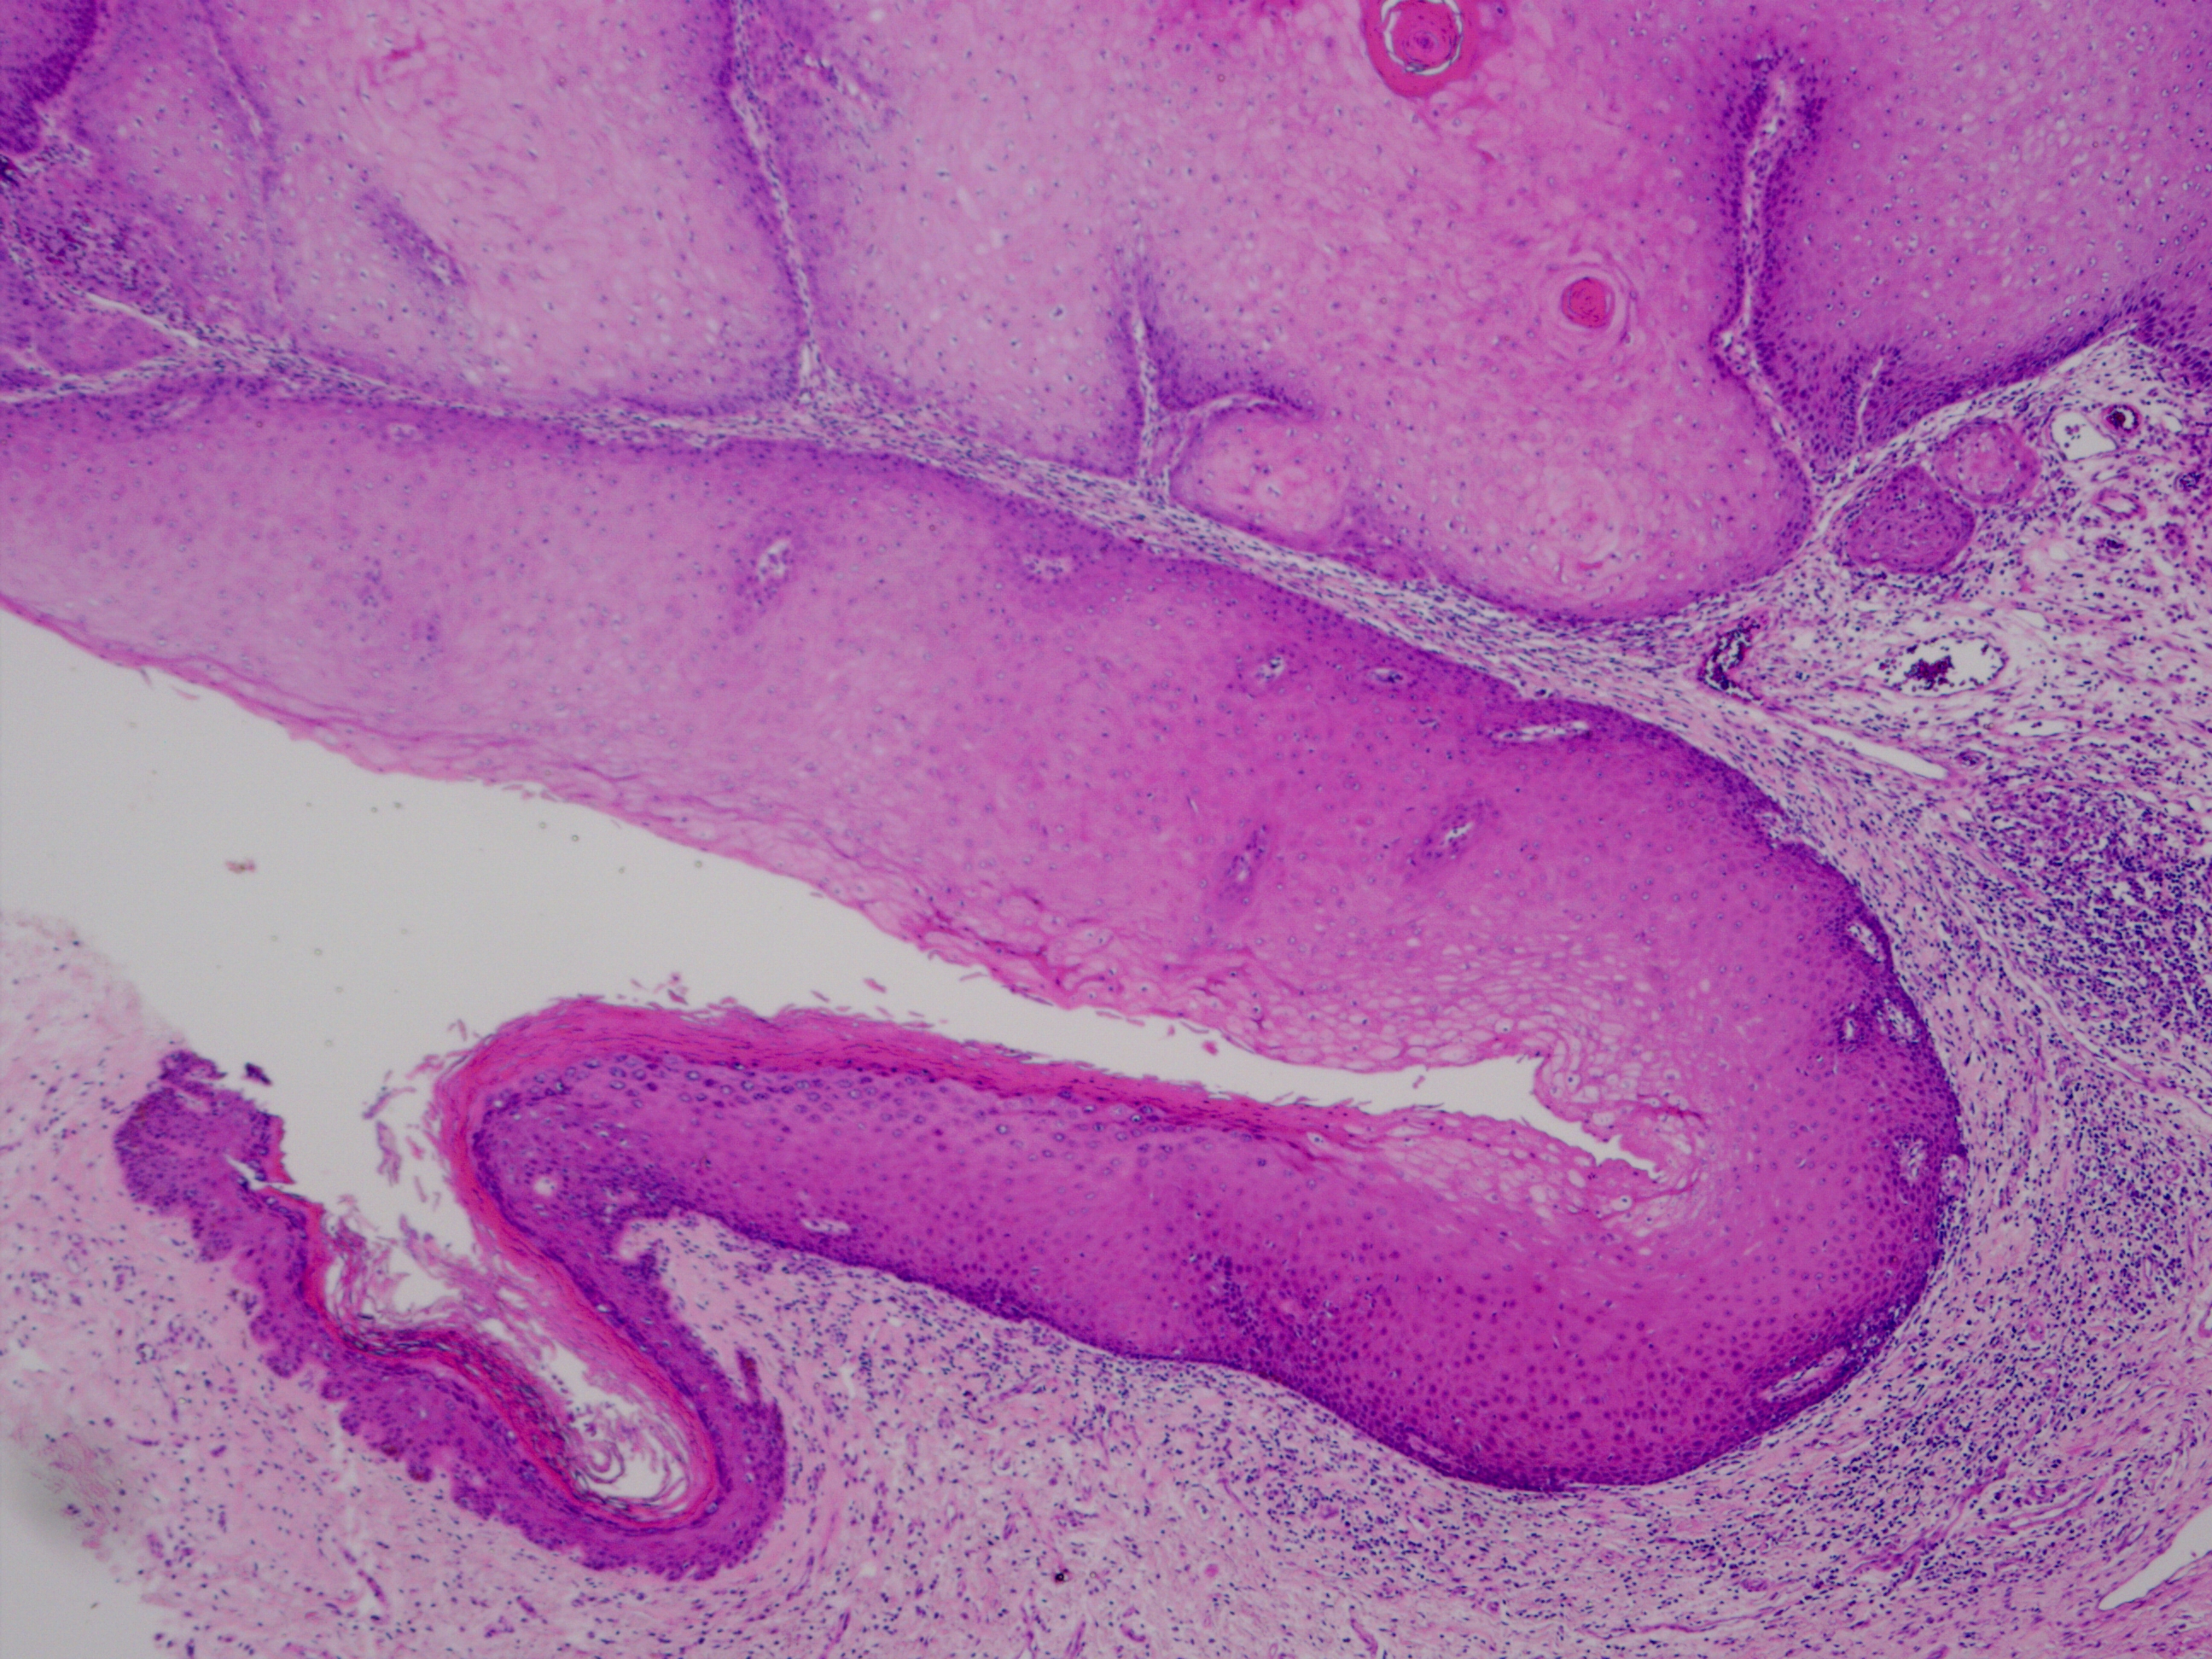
View 1: total magnification 40×.
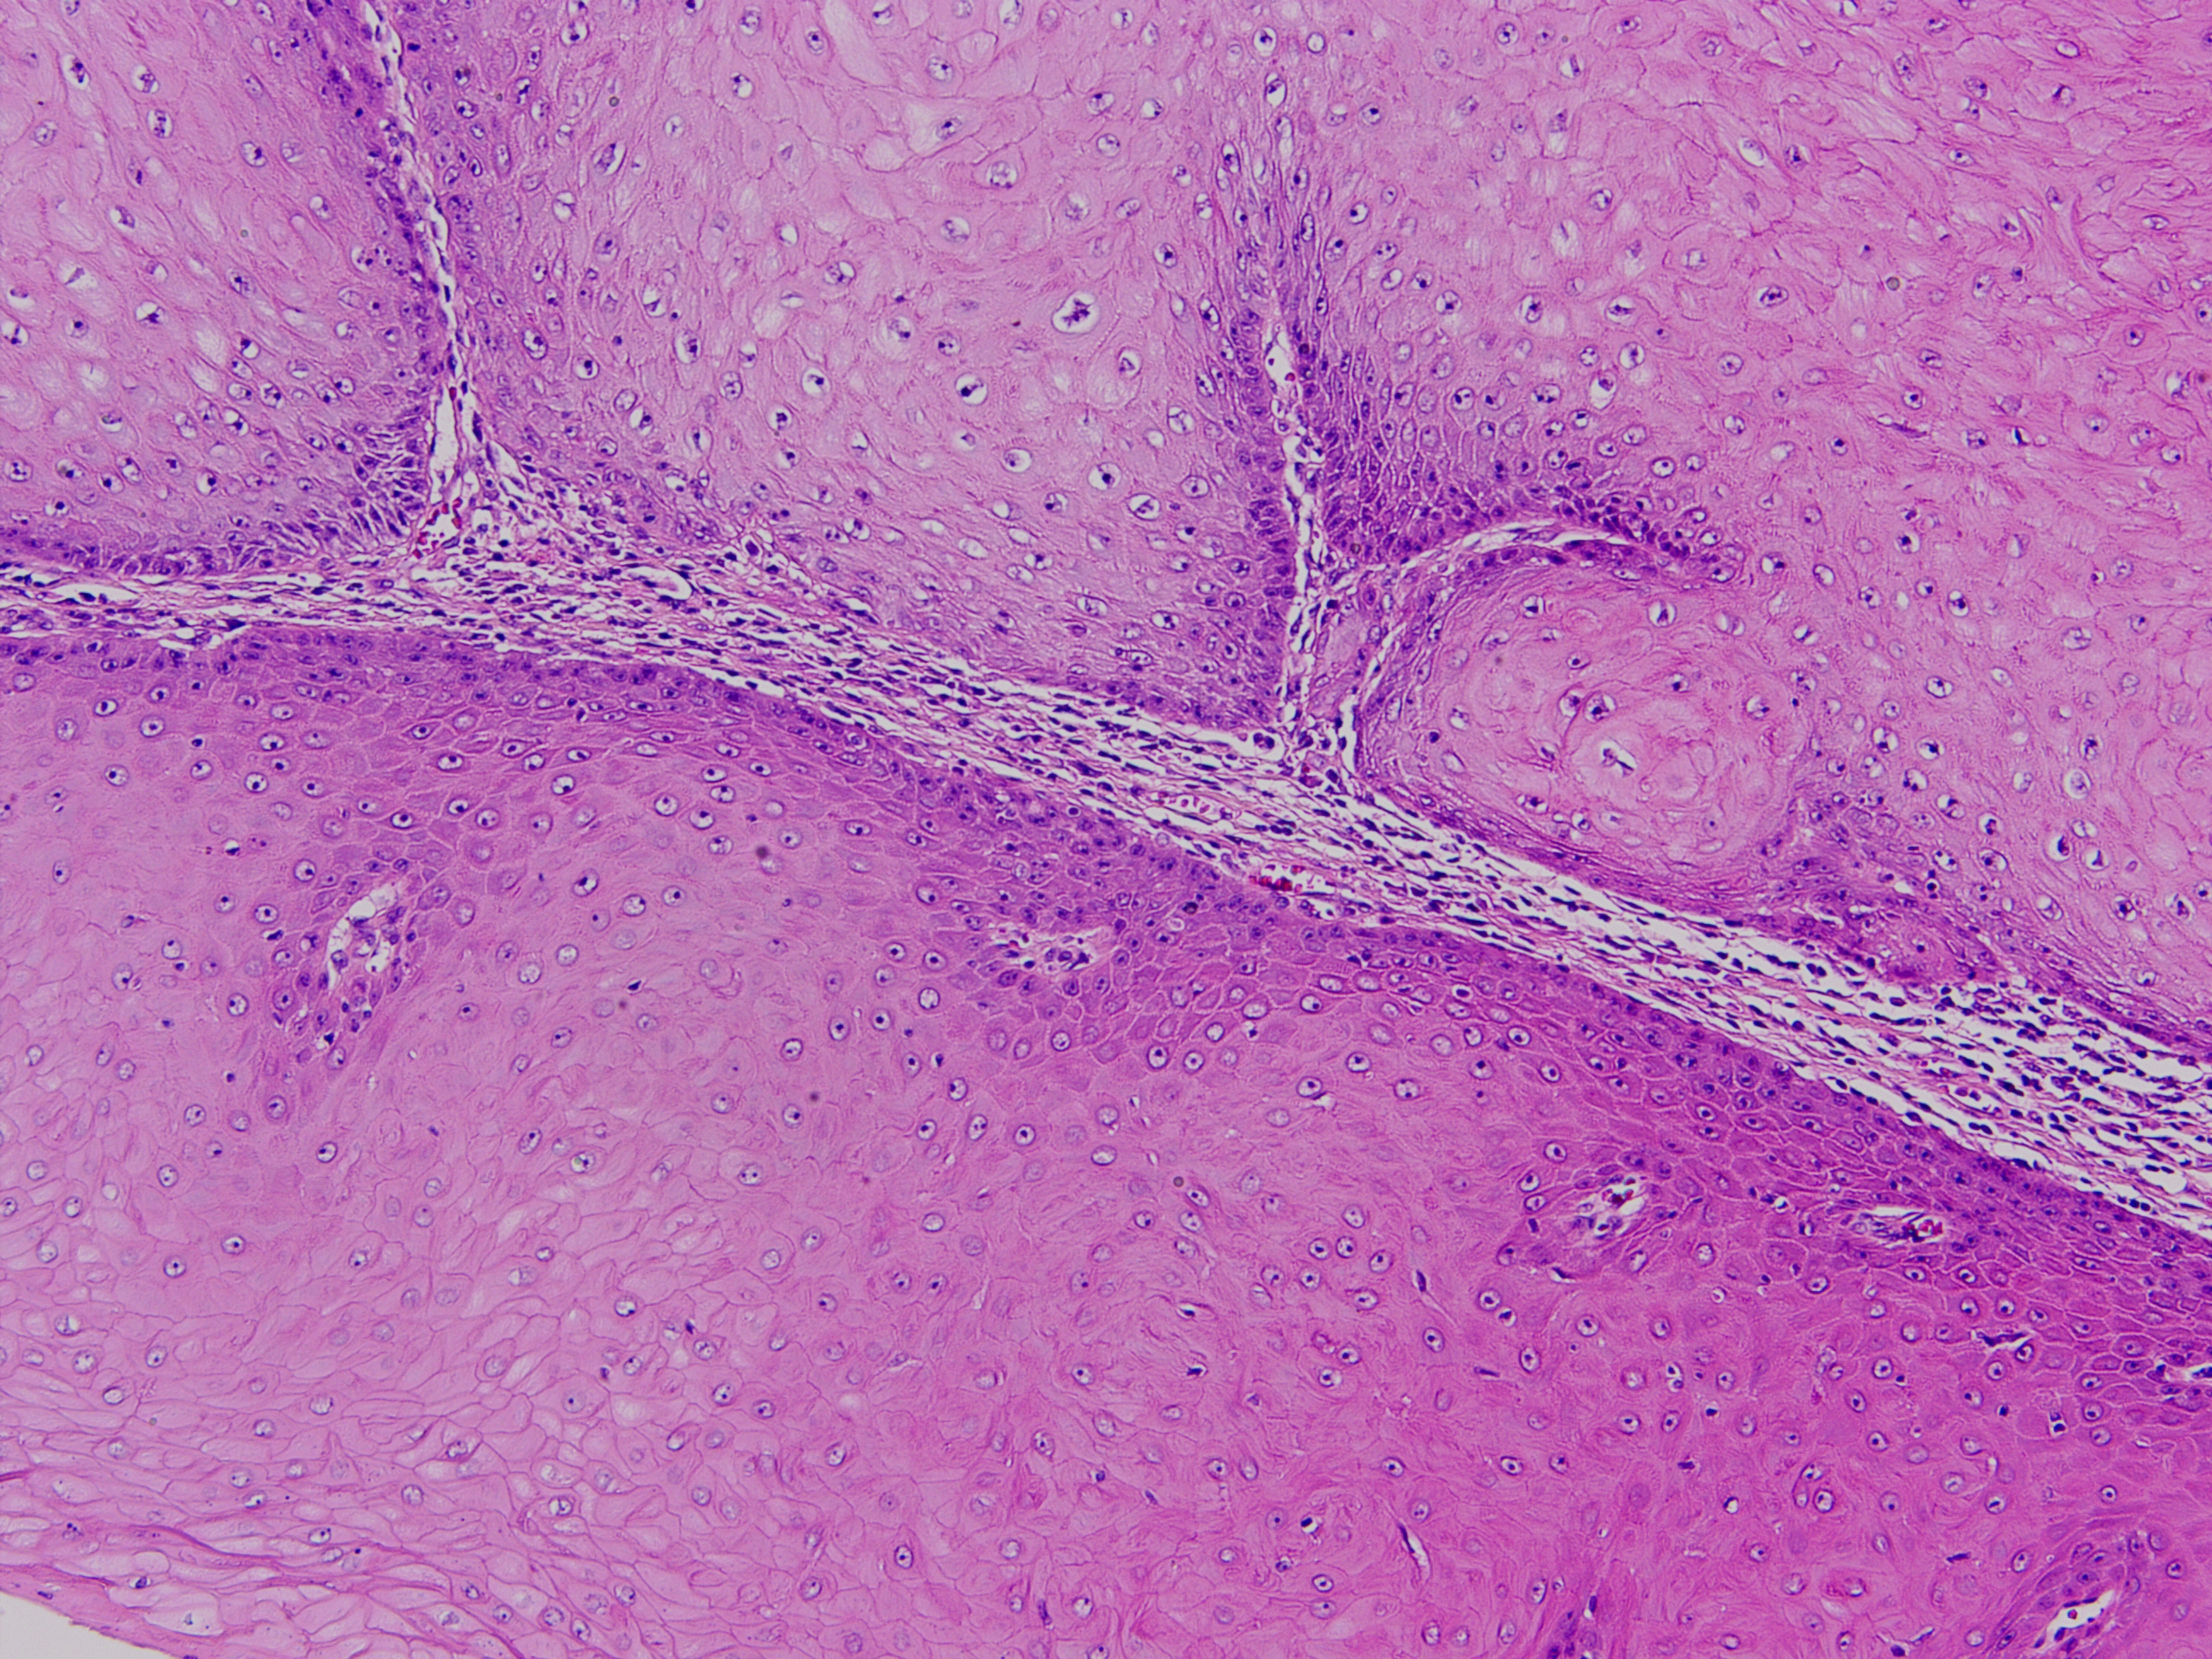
View 2: total magnification 100×.
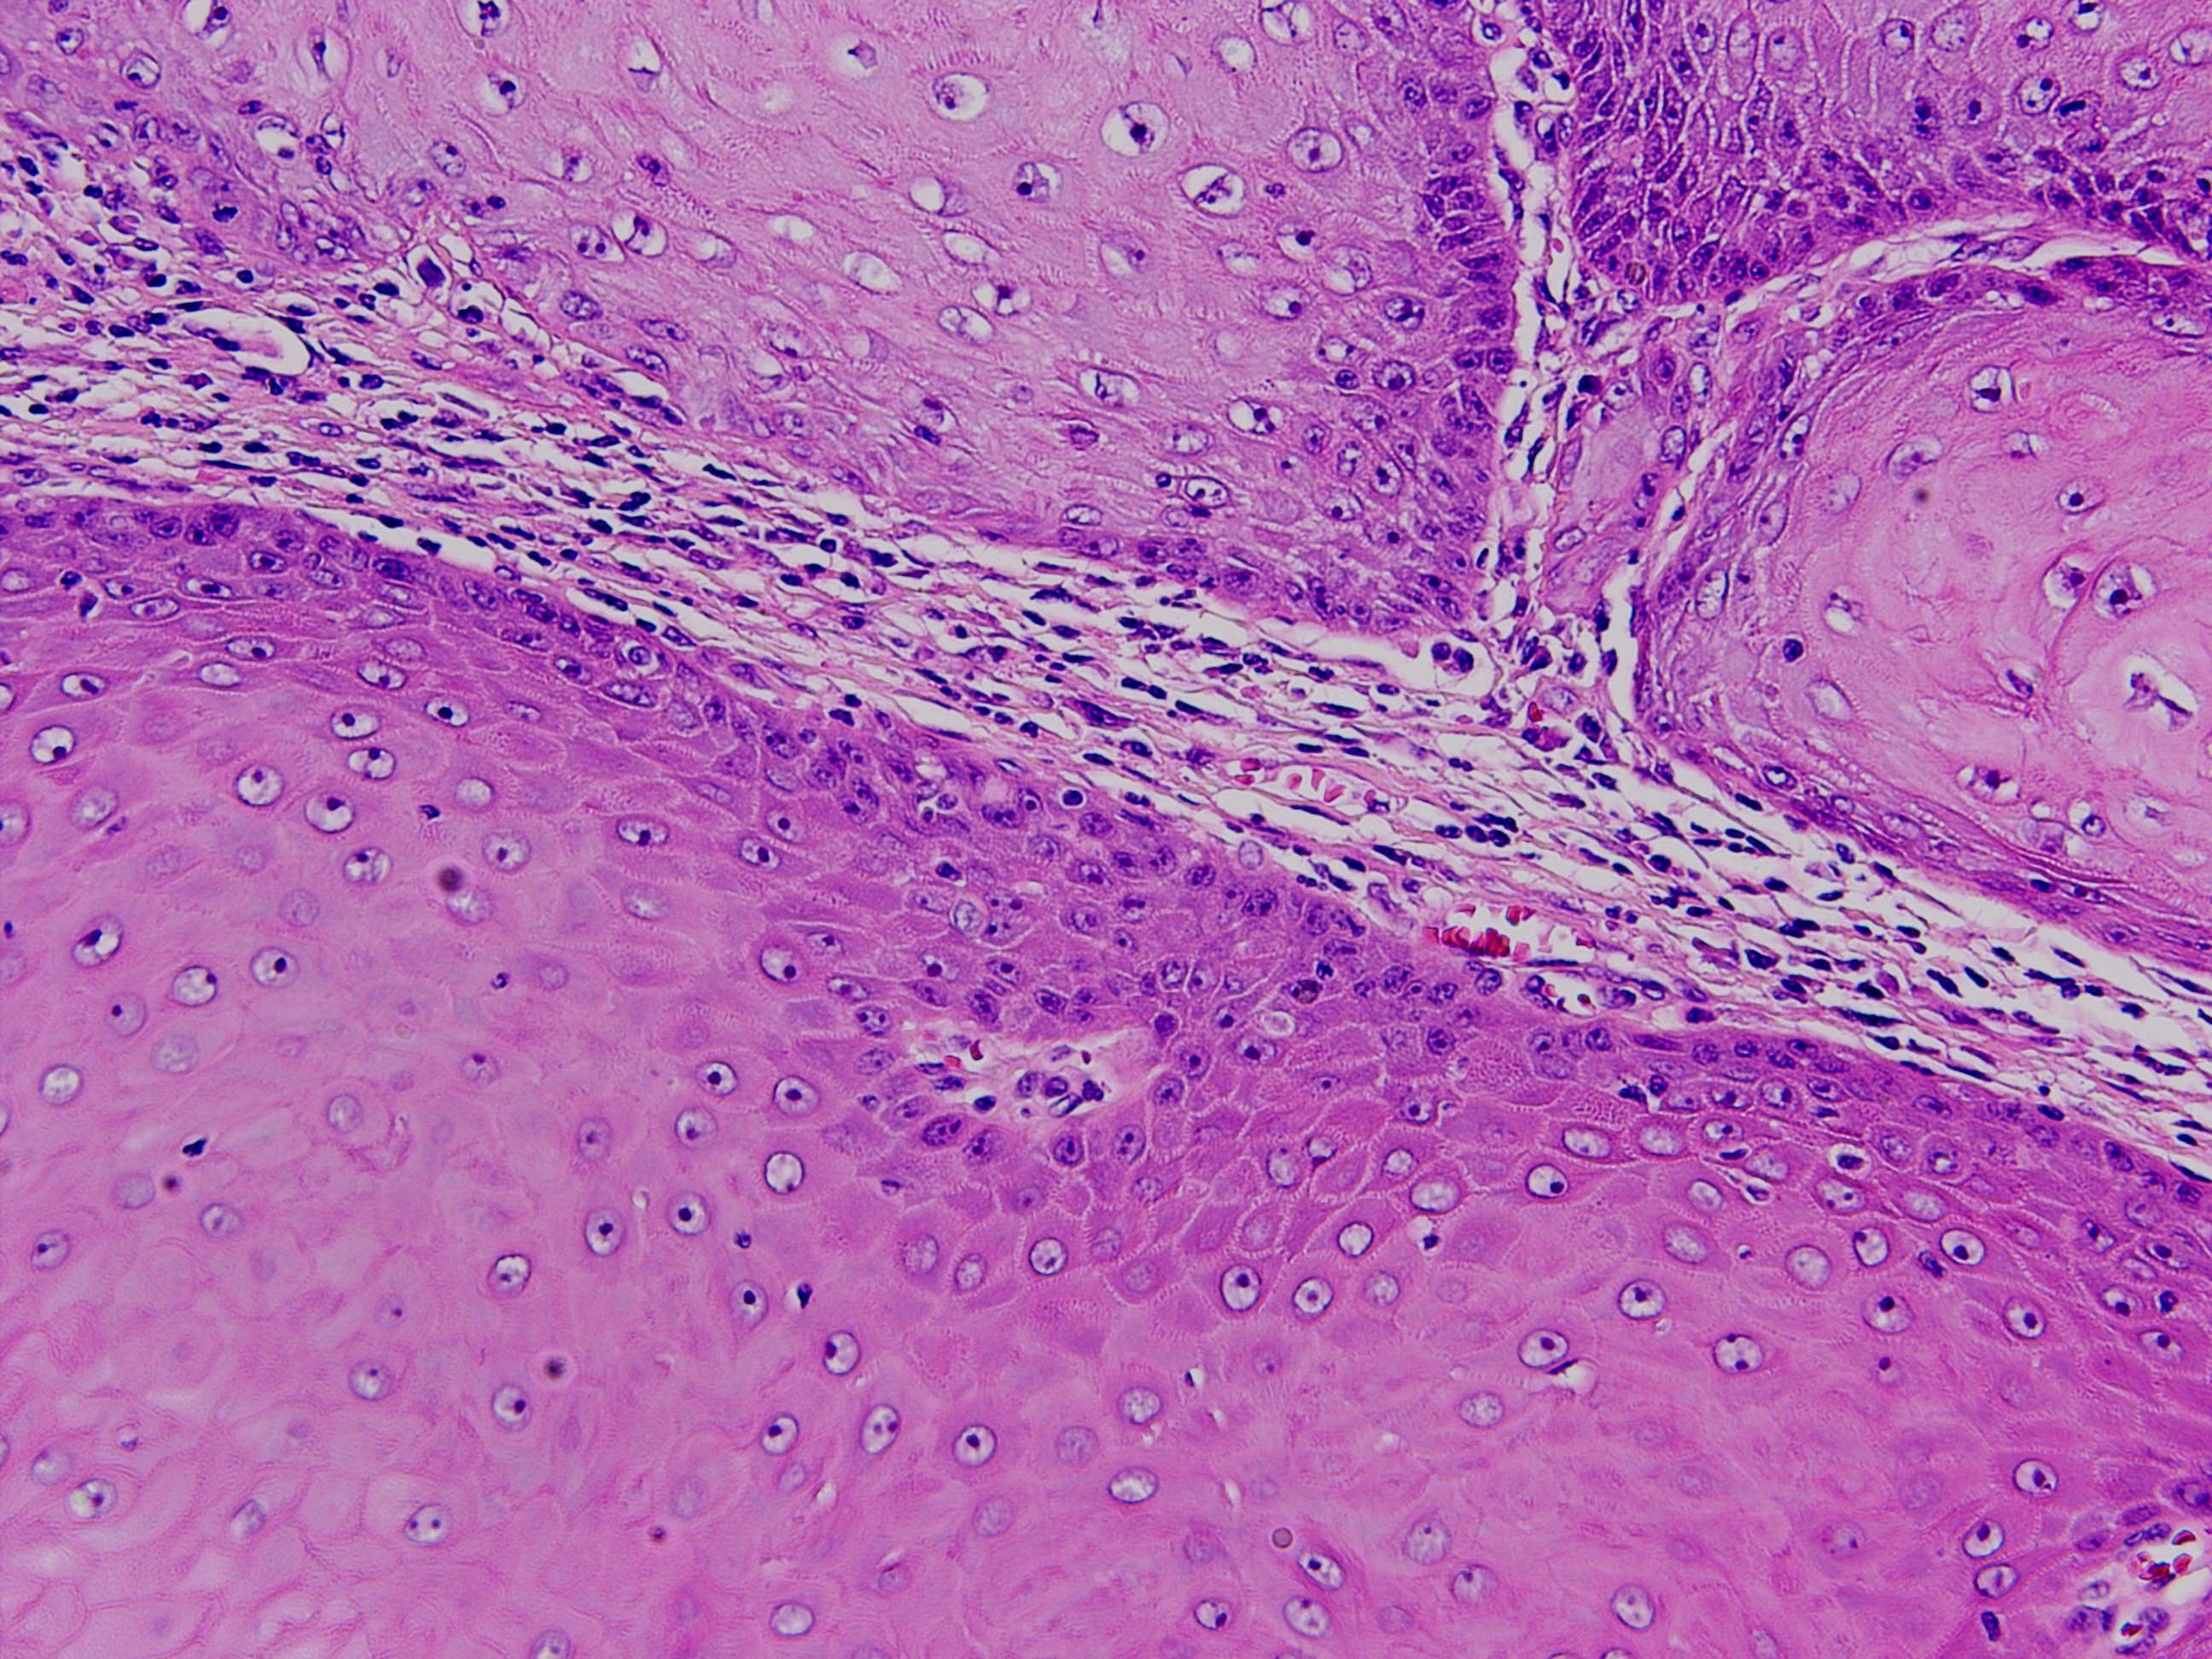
View 3: total magnification 200×.
H&E section from the tongue showing the lesion.
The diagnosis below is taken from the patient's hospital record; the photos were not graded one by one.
The diagnosis is squamous cell carcinoma (SCC), well differentiated.